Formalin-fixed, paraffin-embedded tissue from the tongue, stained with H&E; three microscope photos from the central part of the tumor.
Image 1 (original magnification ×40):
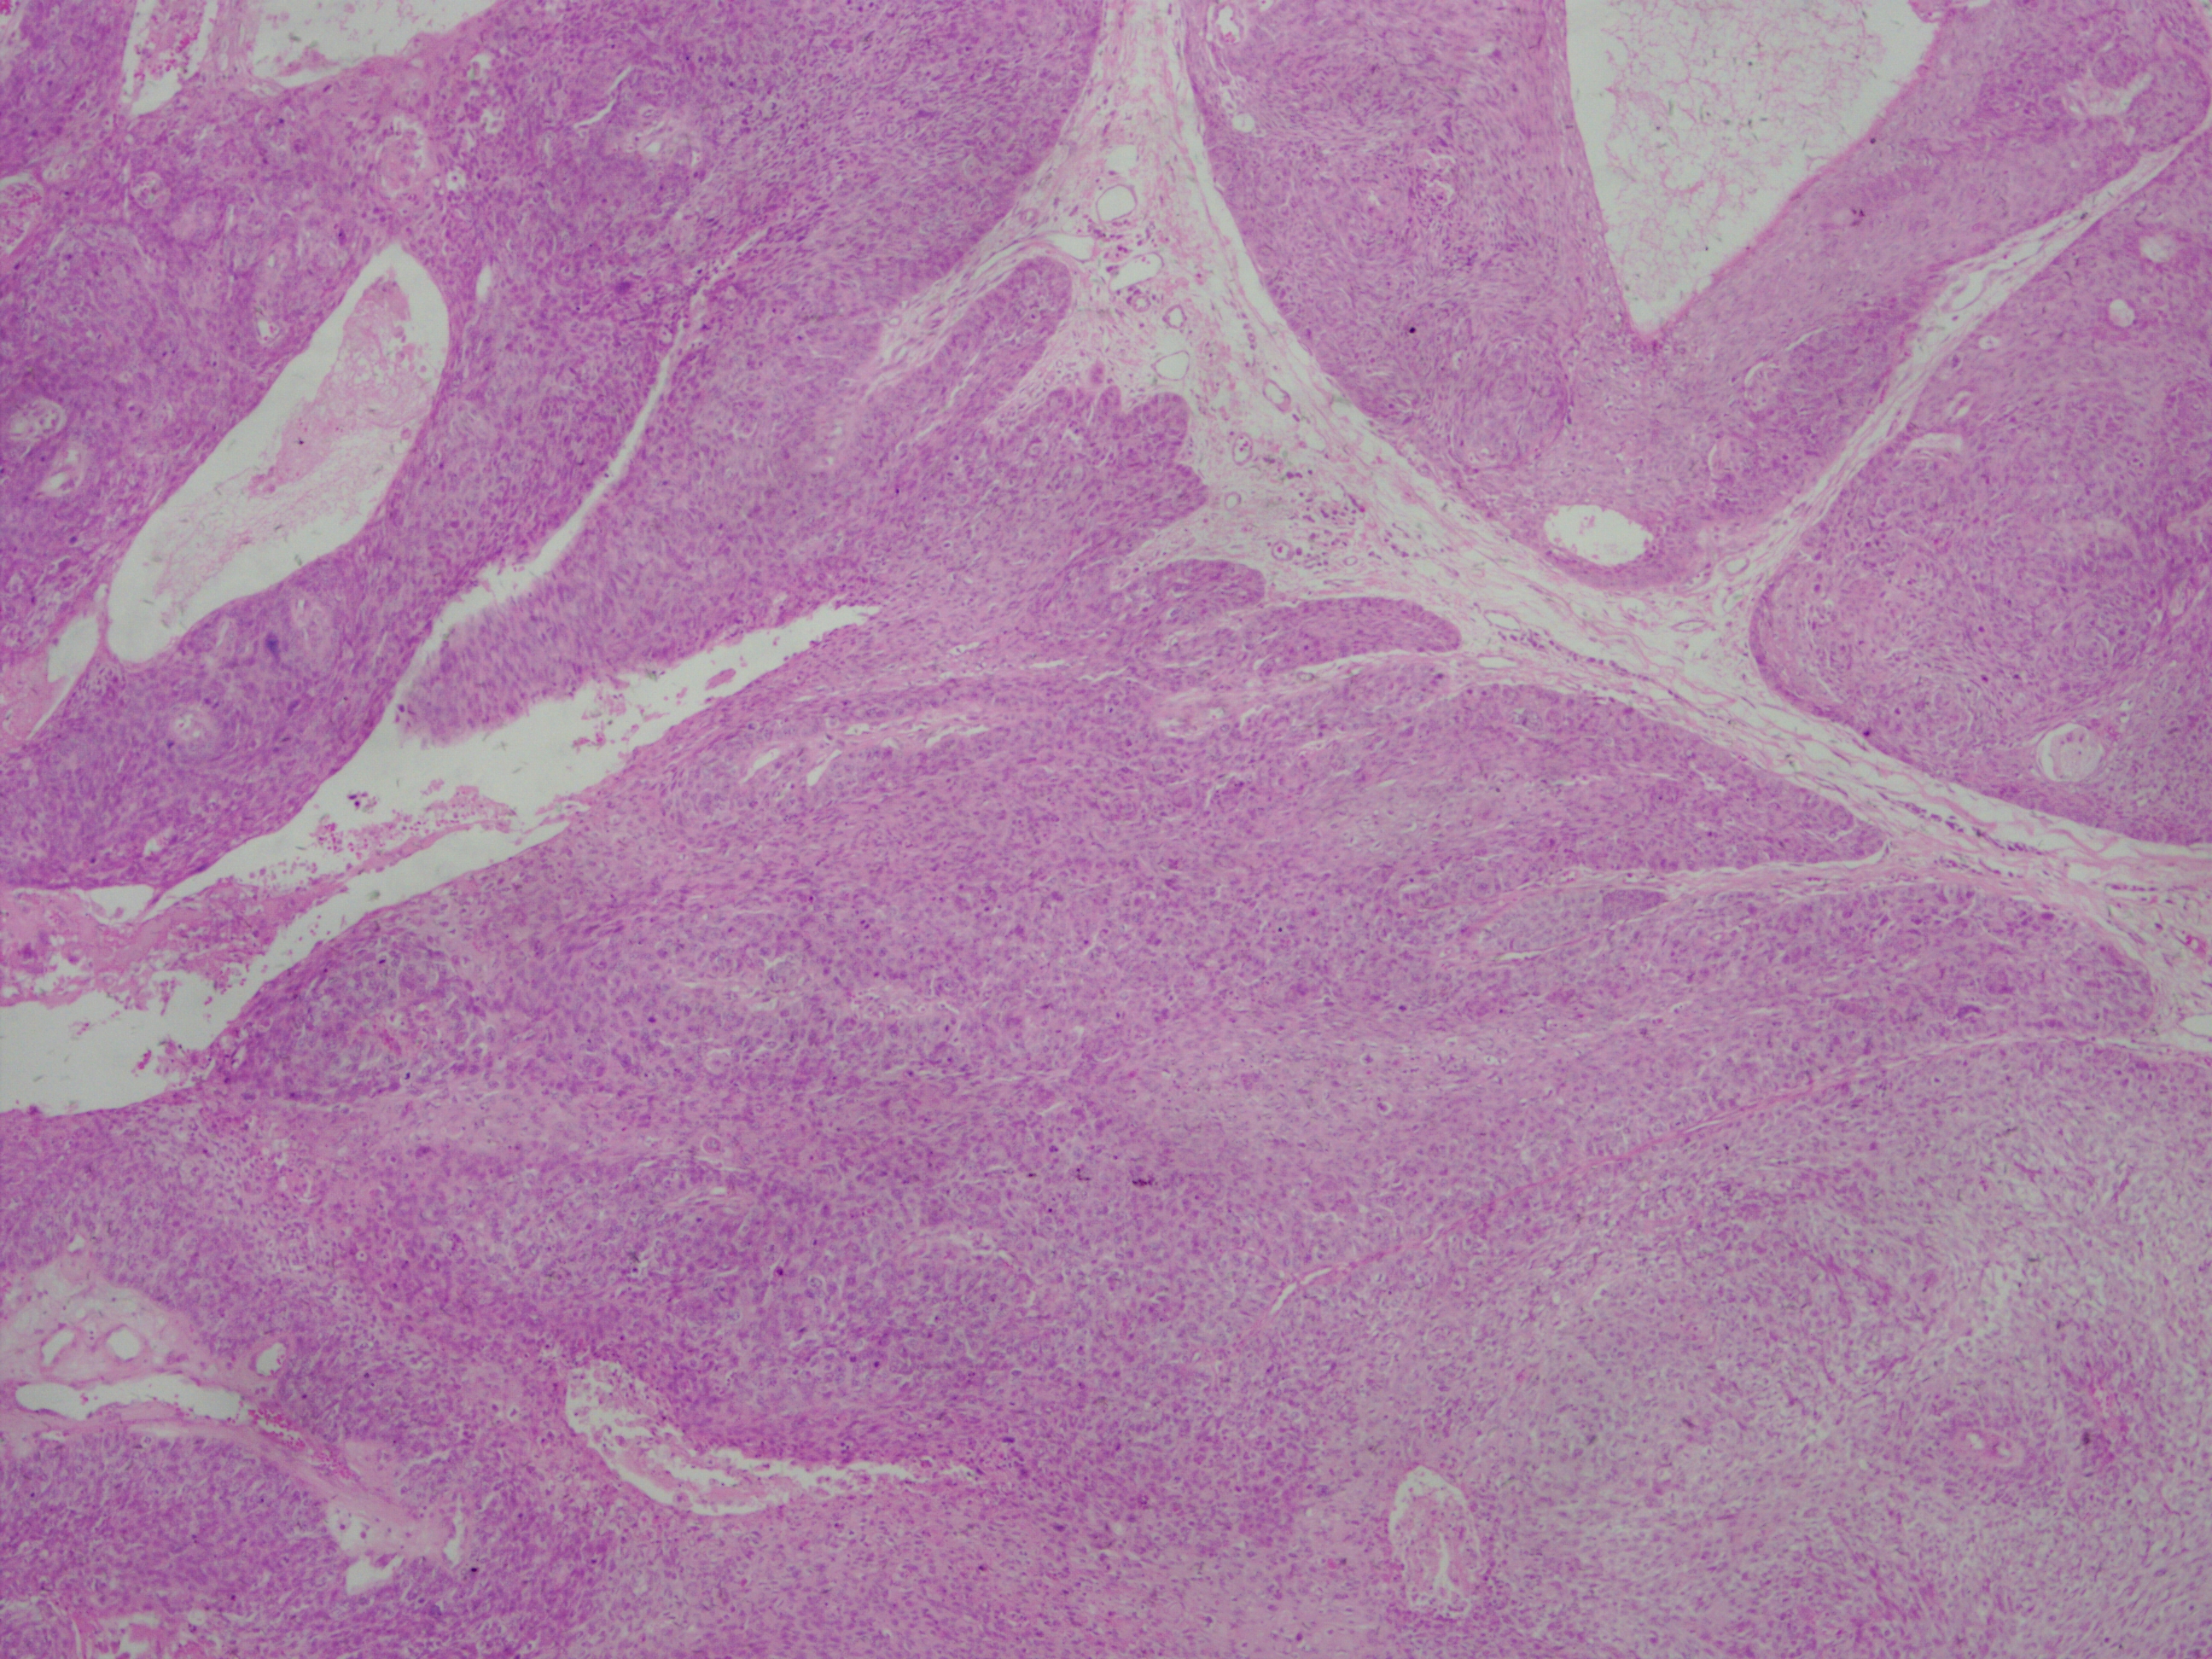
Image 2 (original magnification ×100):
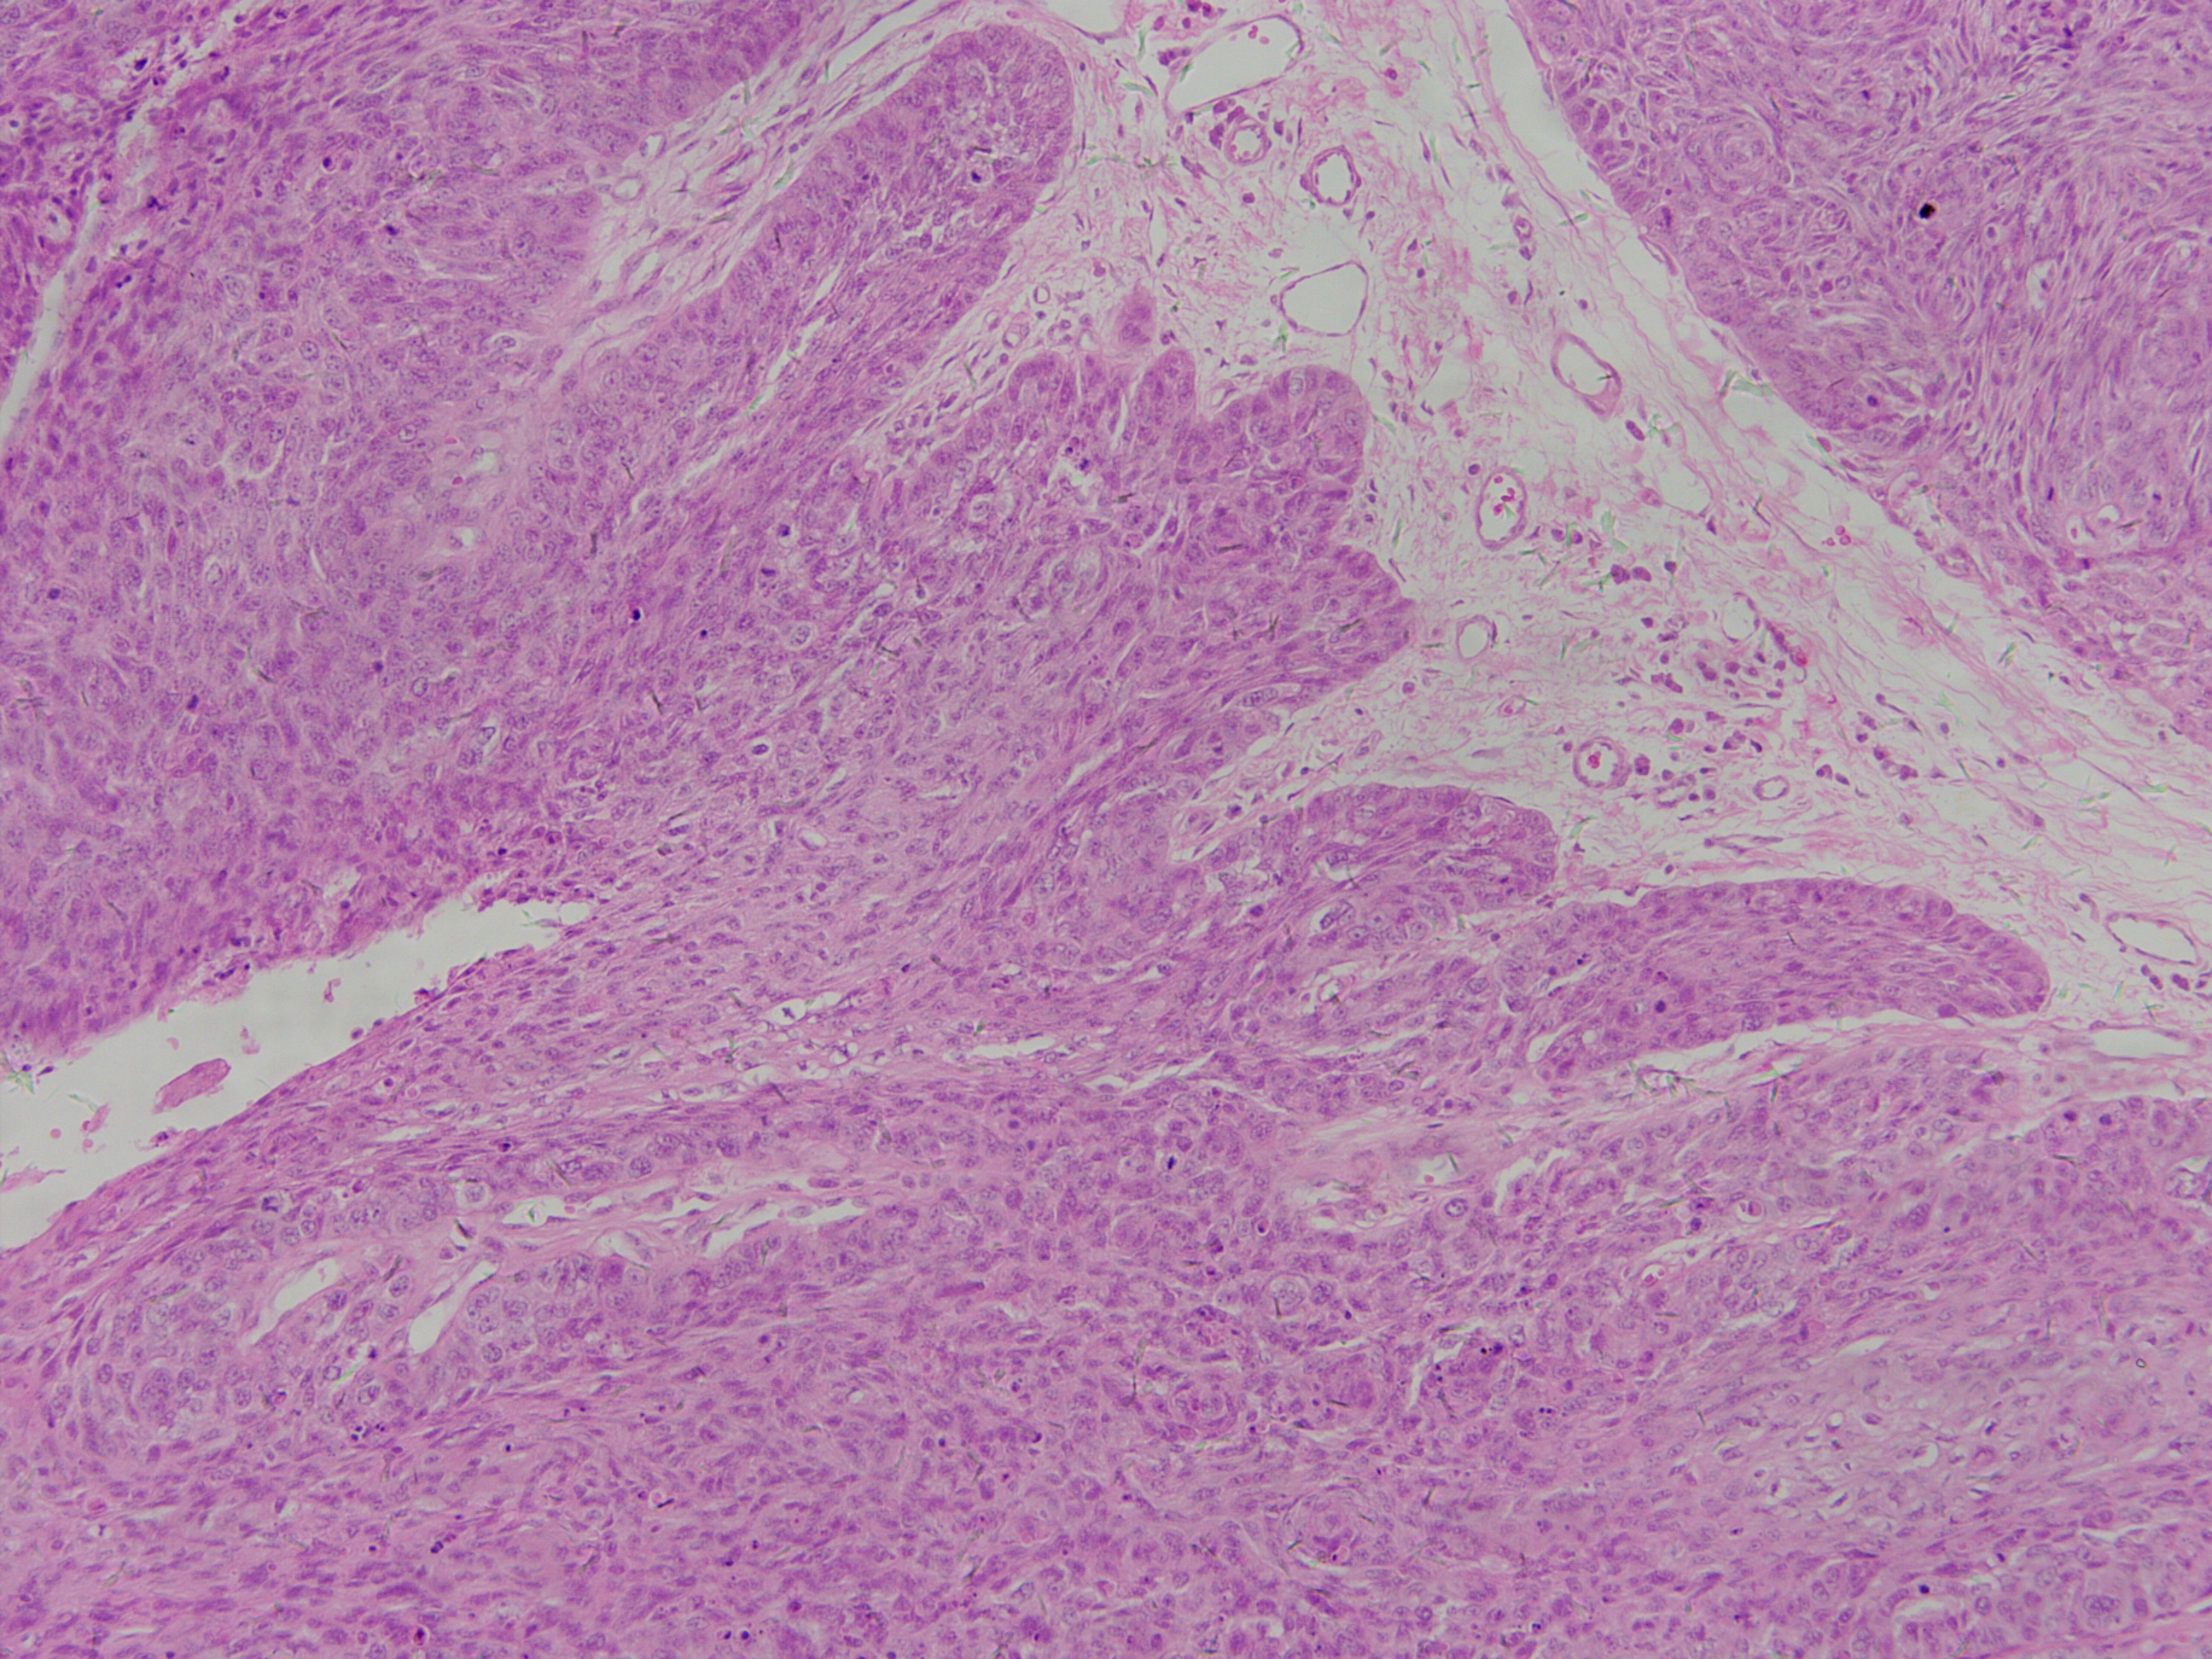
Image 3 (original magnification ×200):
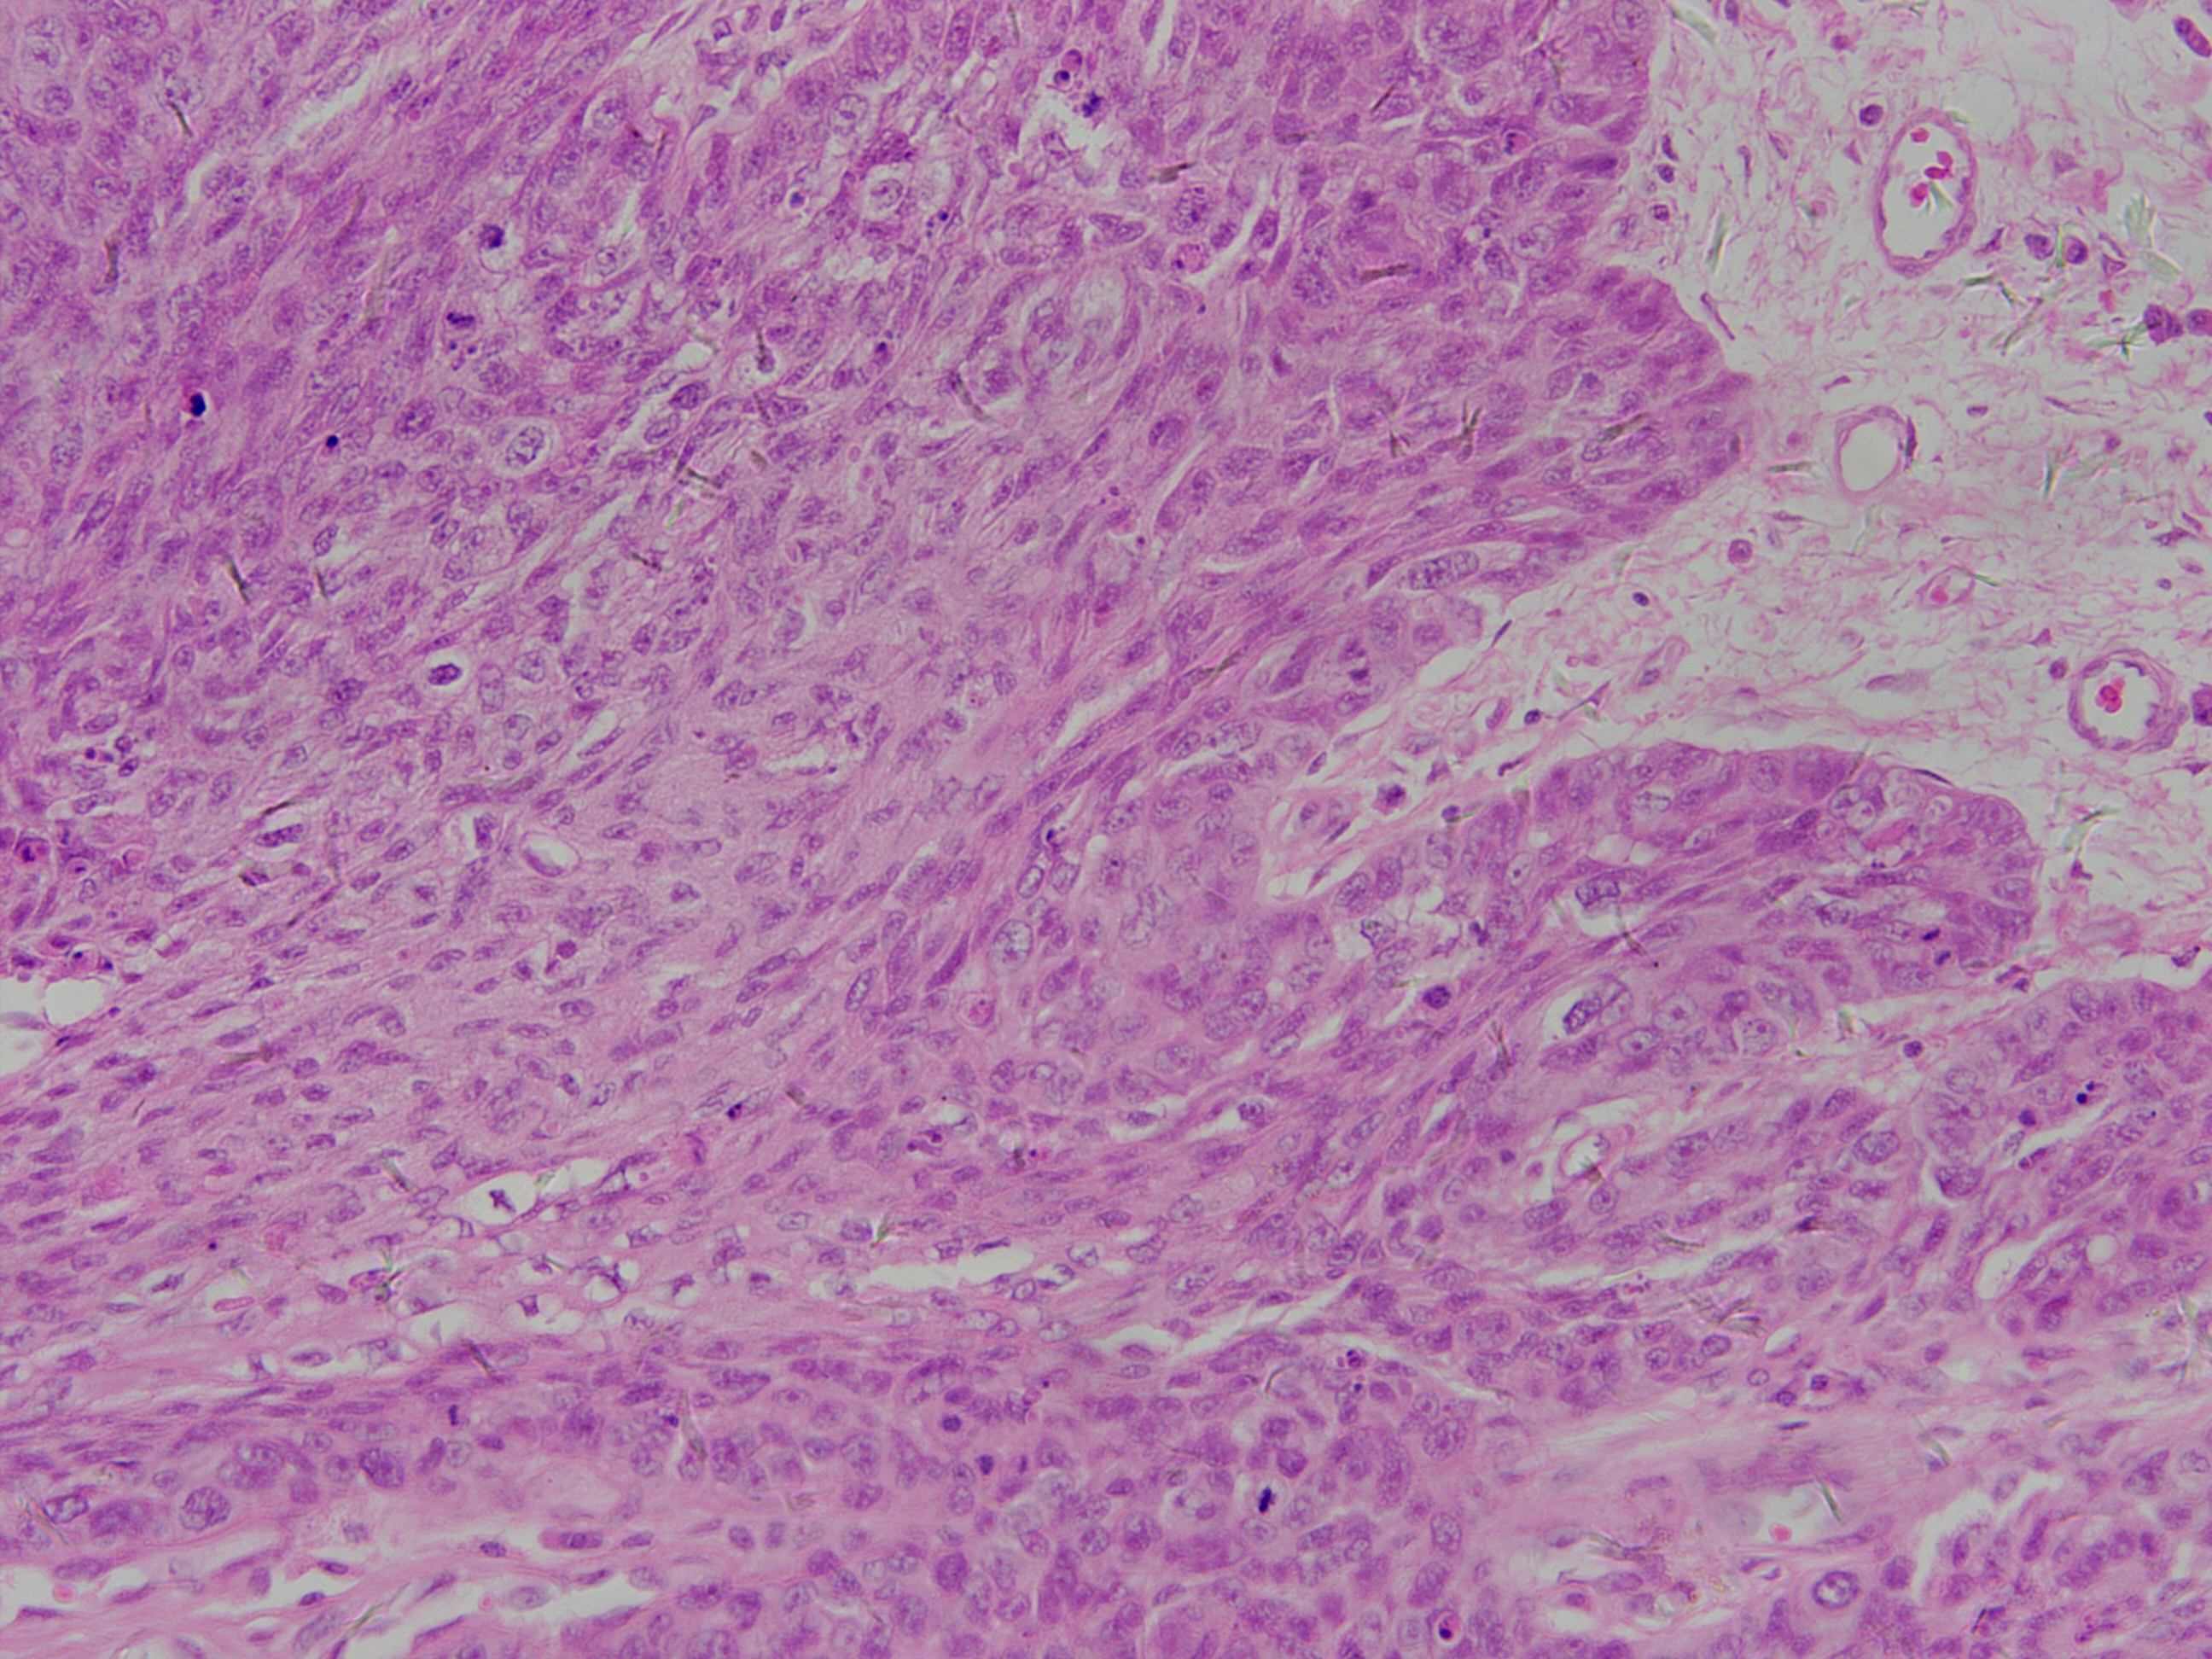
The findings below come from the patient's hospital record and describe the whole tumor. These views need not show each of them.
The recorded diagnosis is moderately differentiated squamous cell carcinoma of the tongue. There is no record of vascular invasion, perineural invasion or lymph node metastasis. The resection margin was negative.